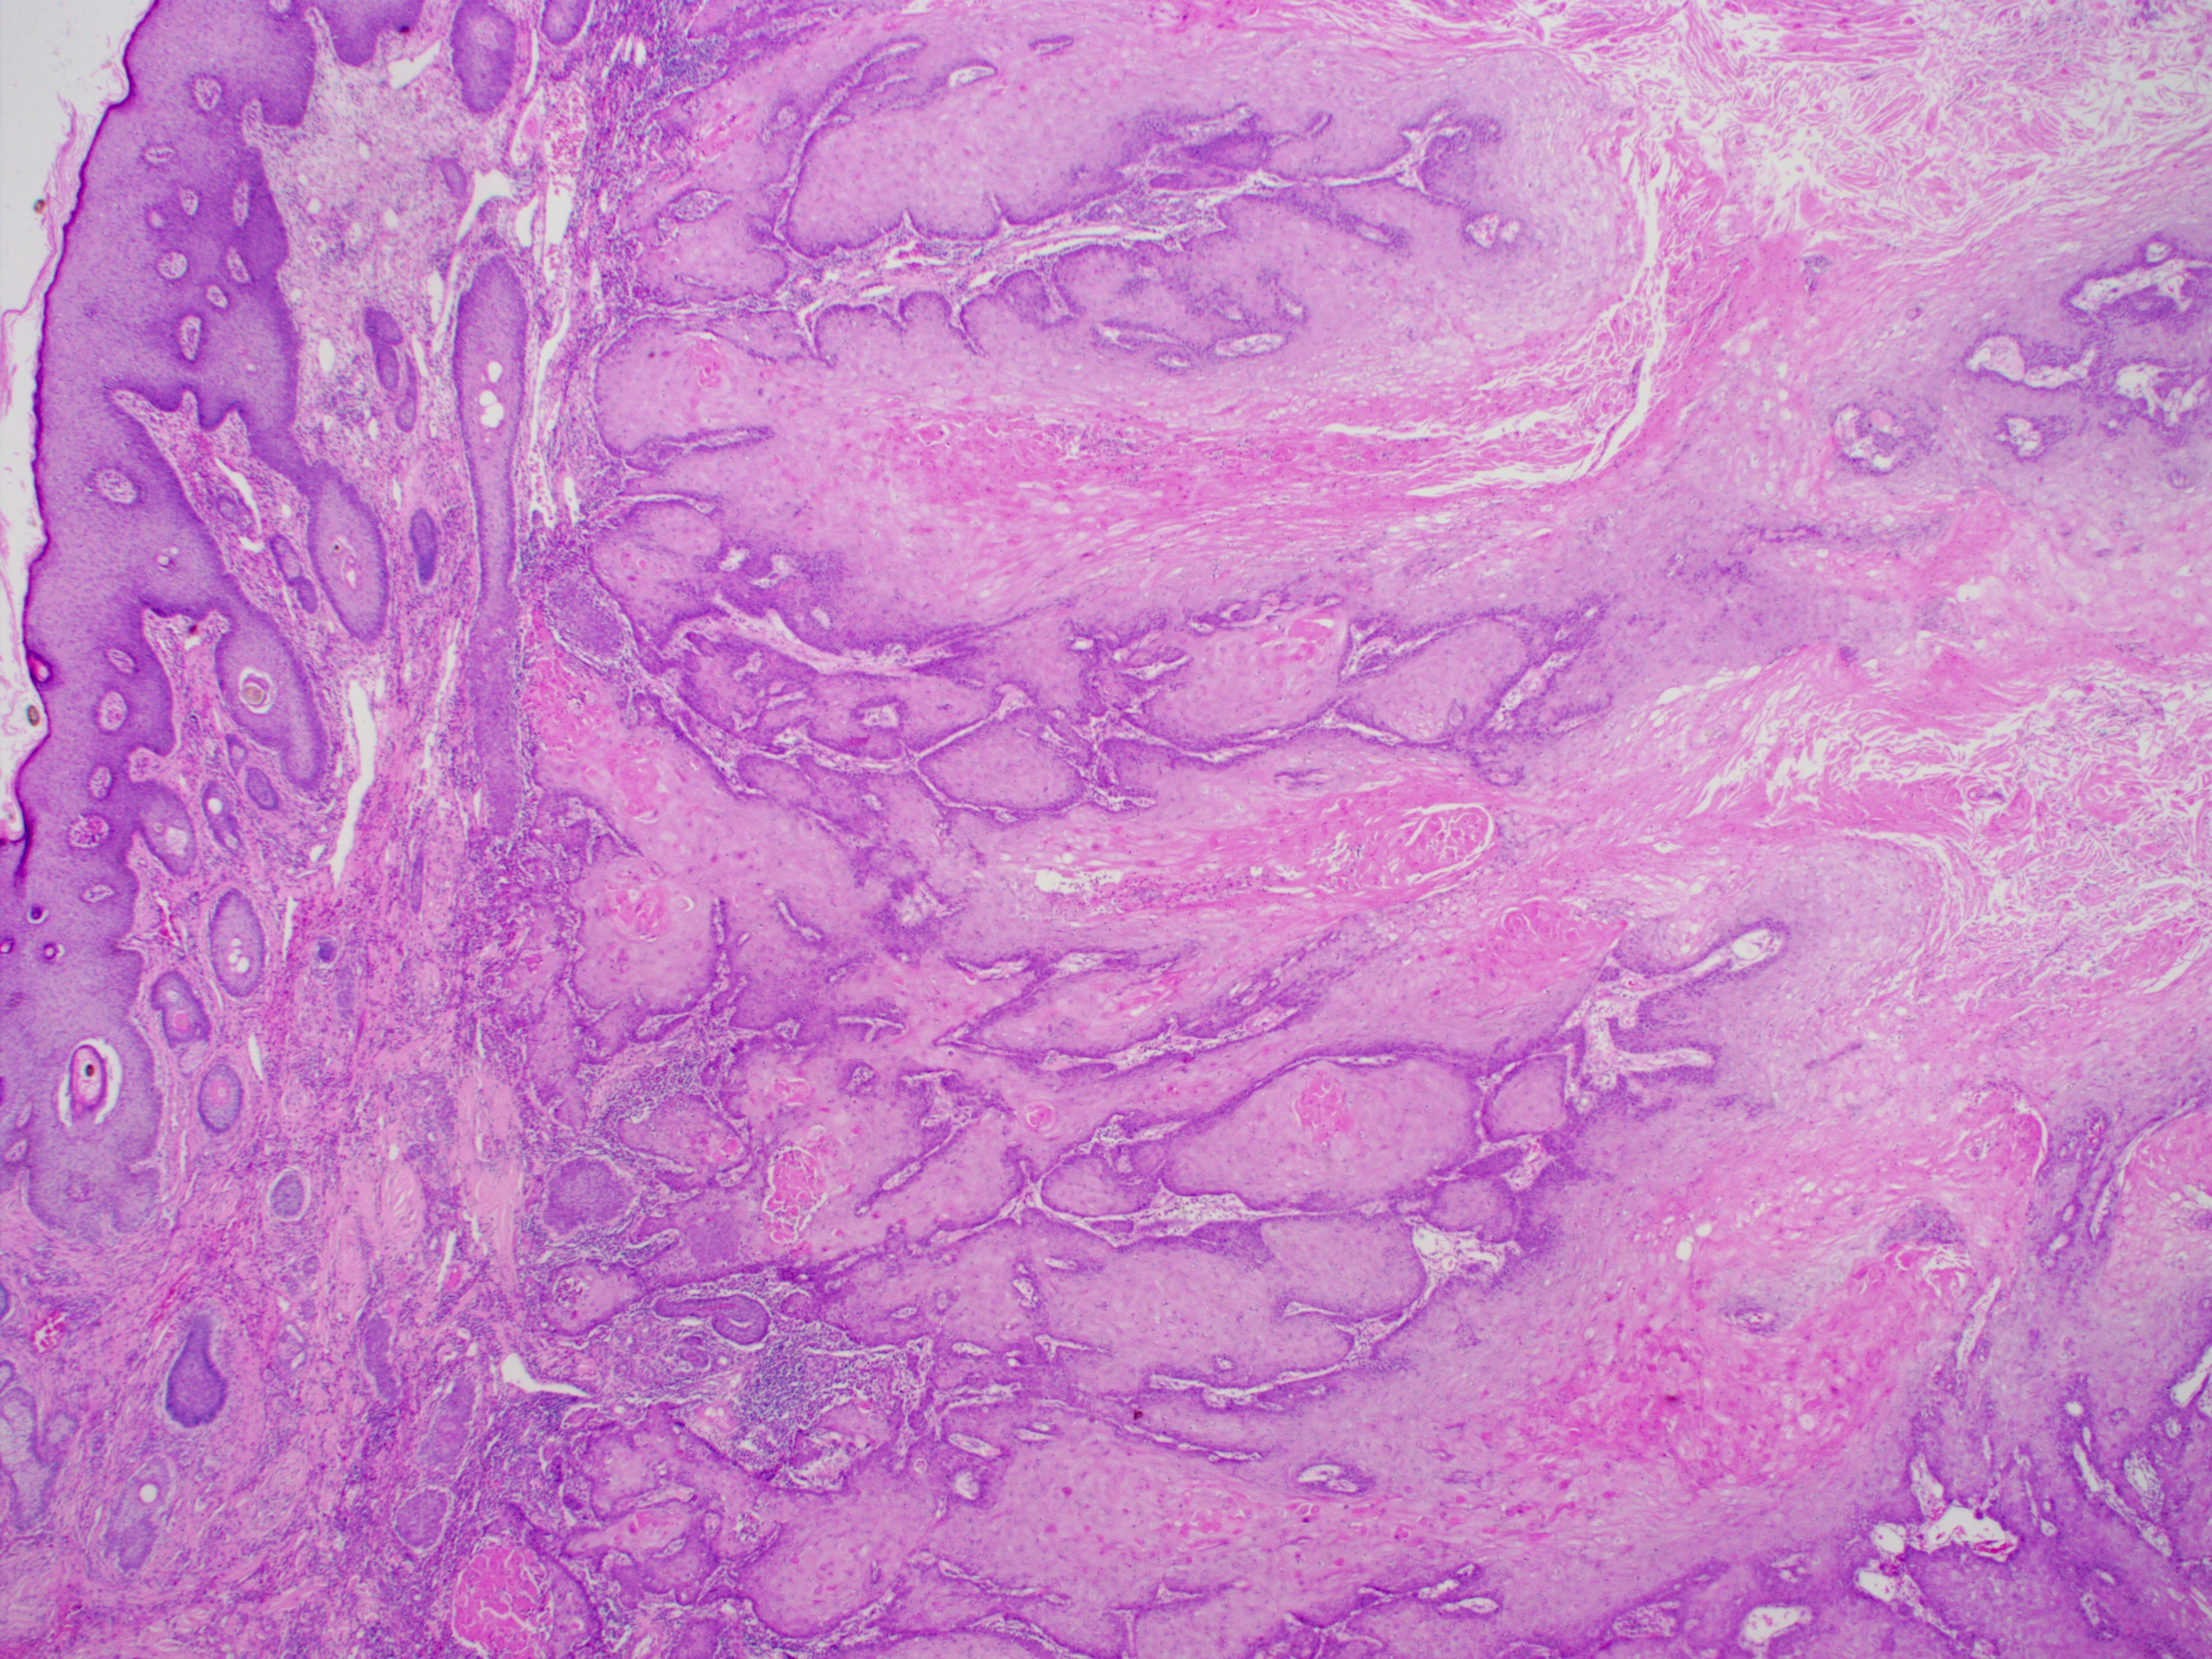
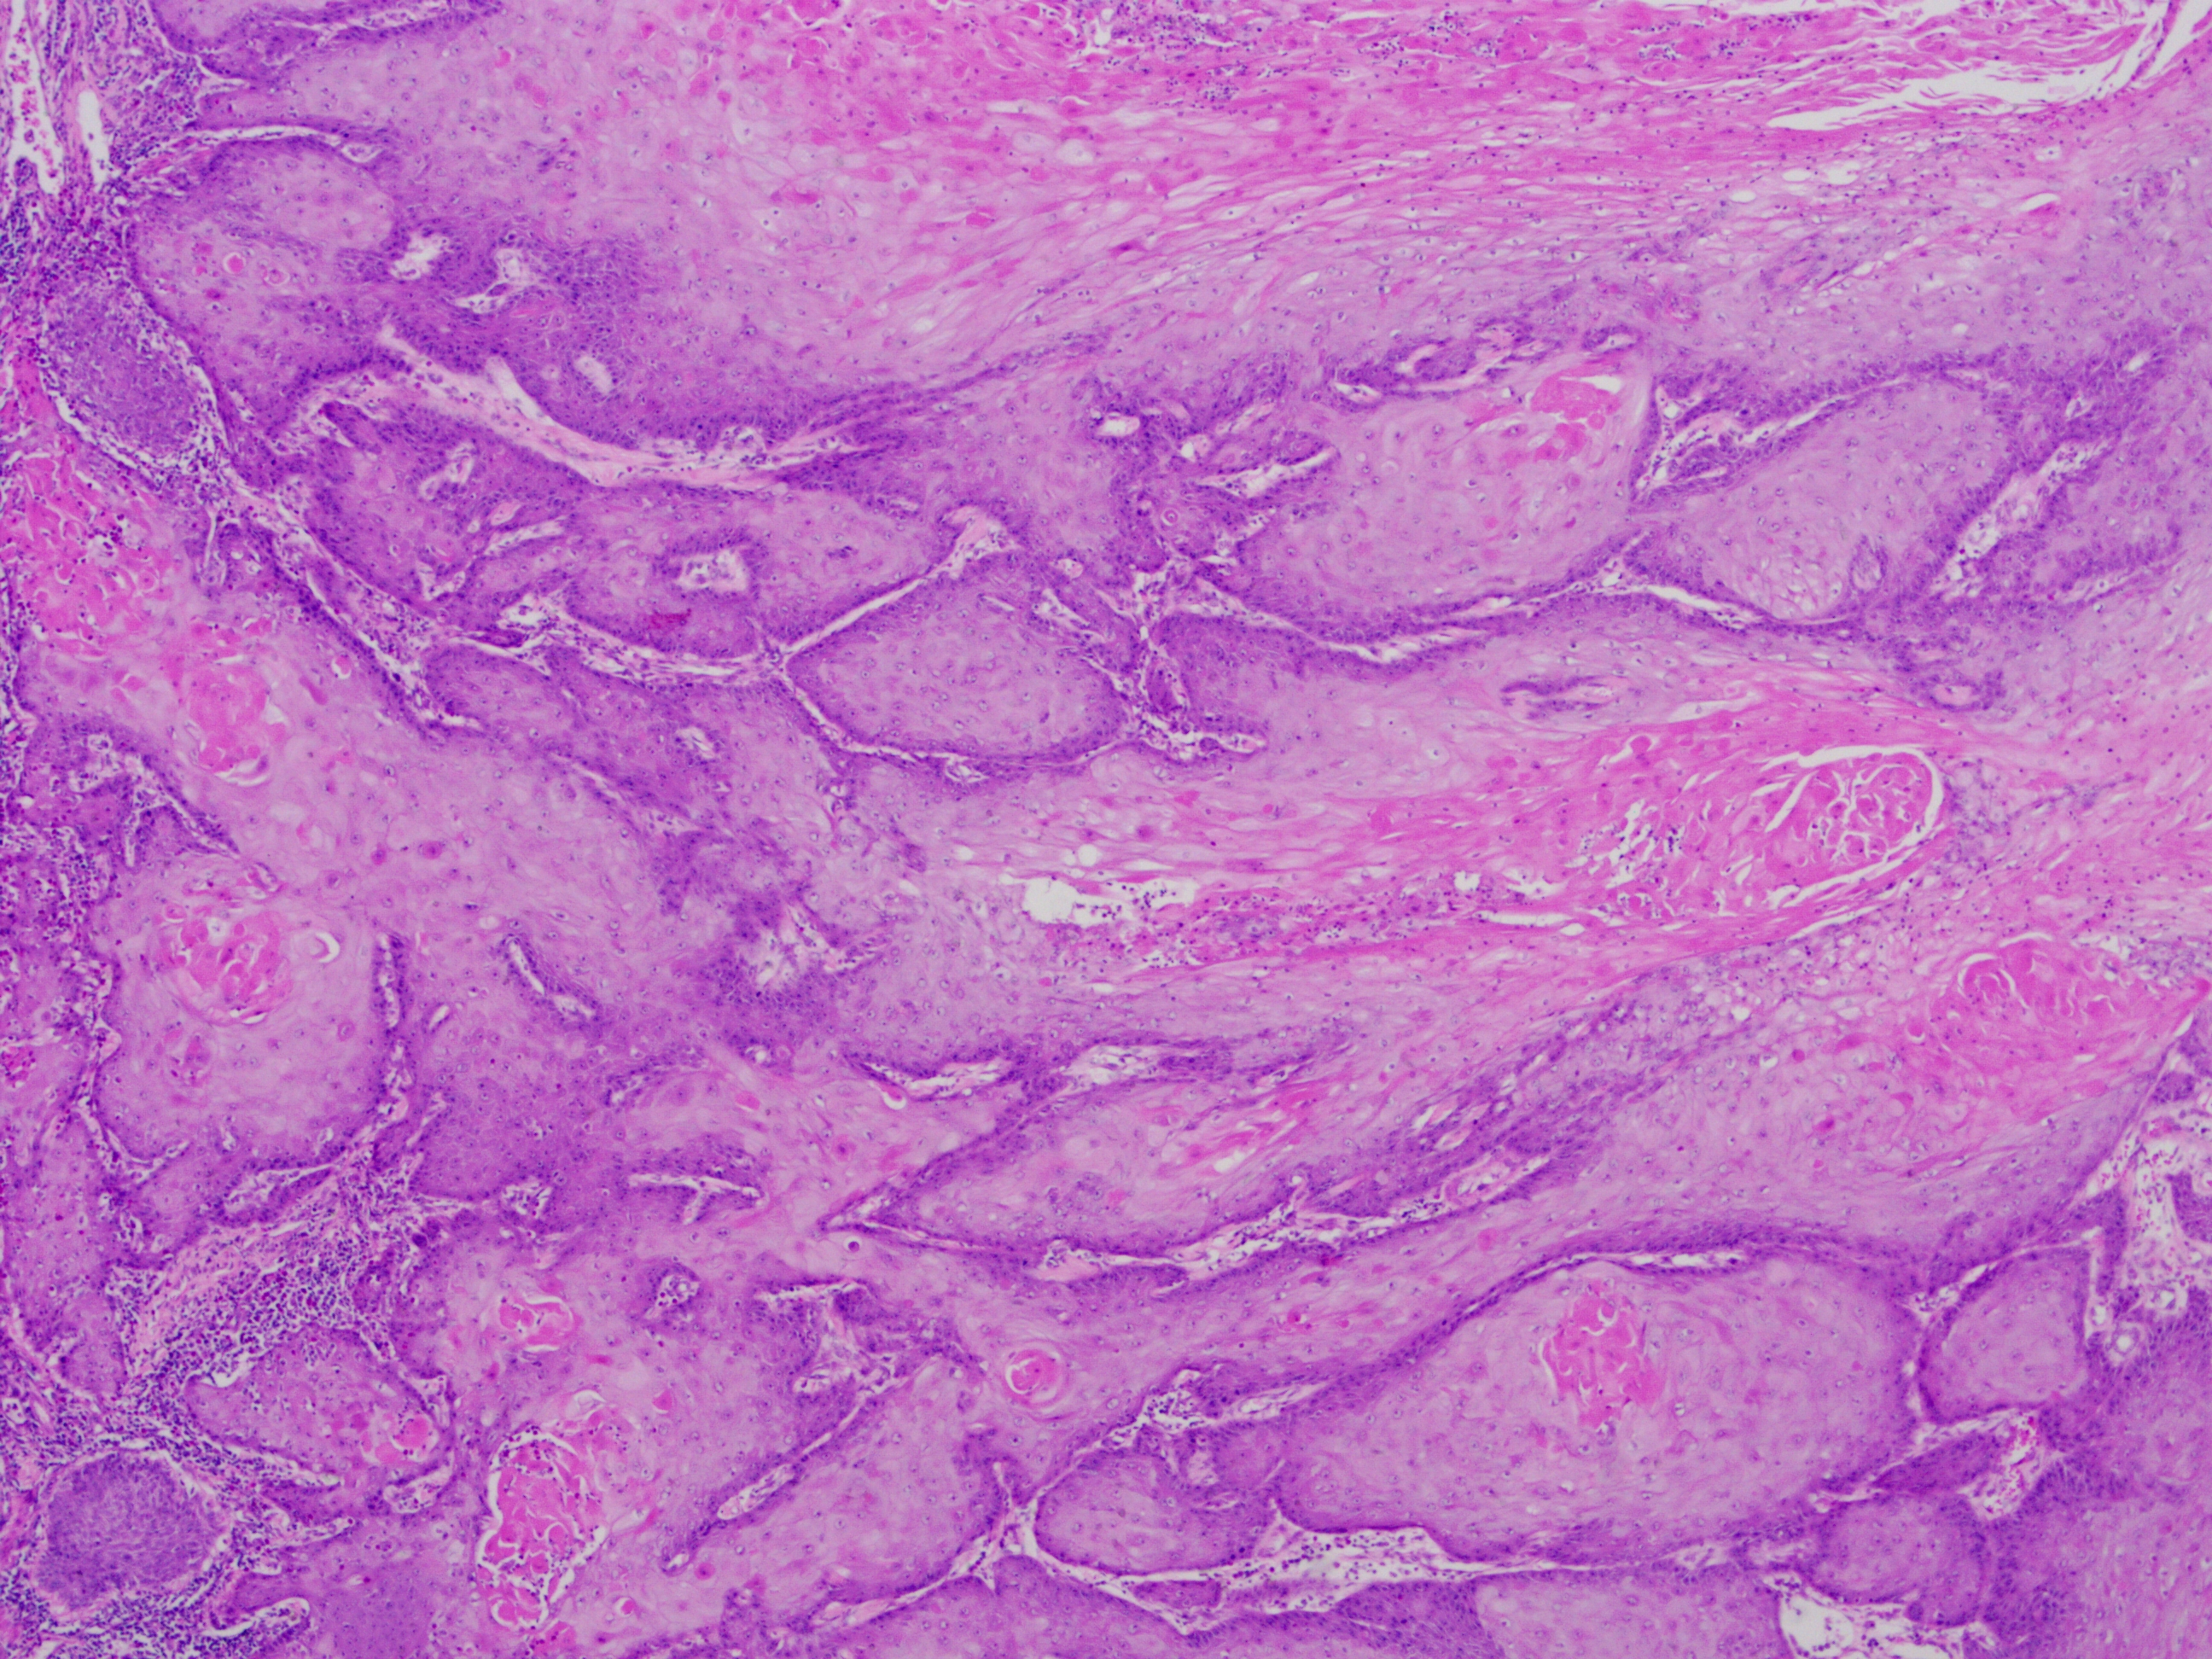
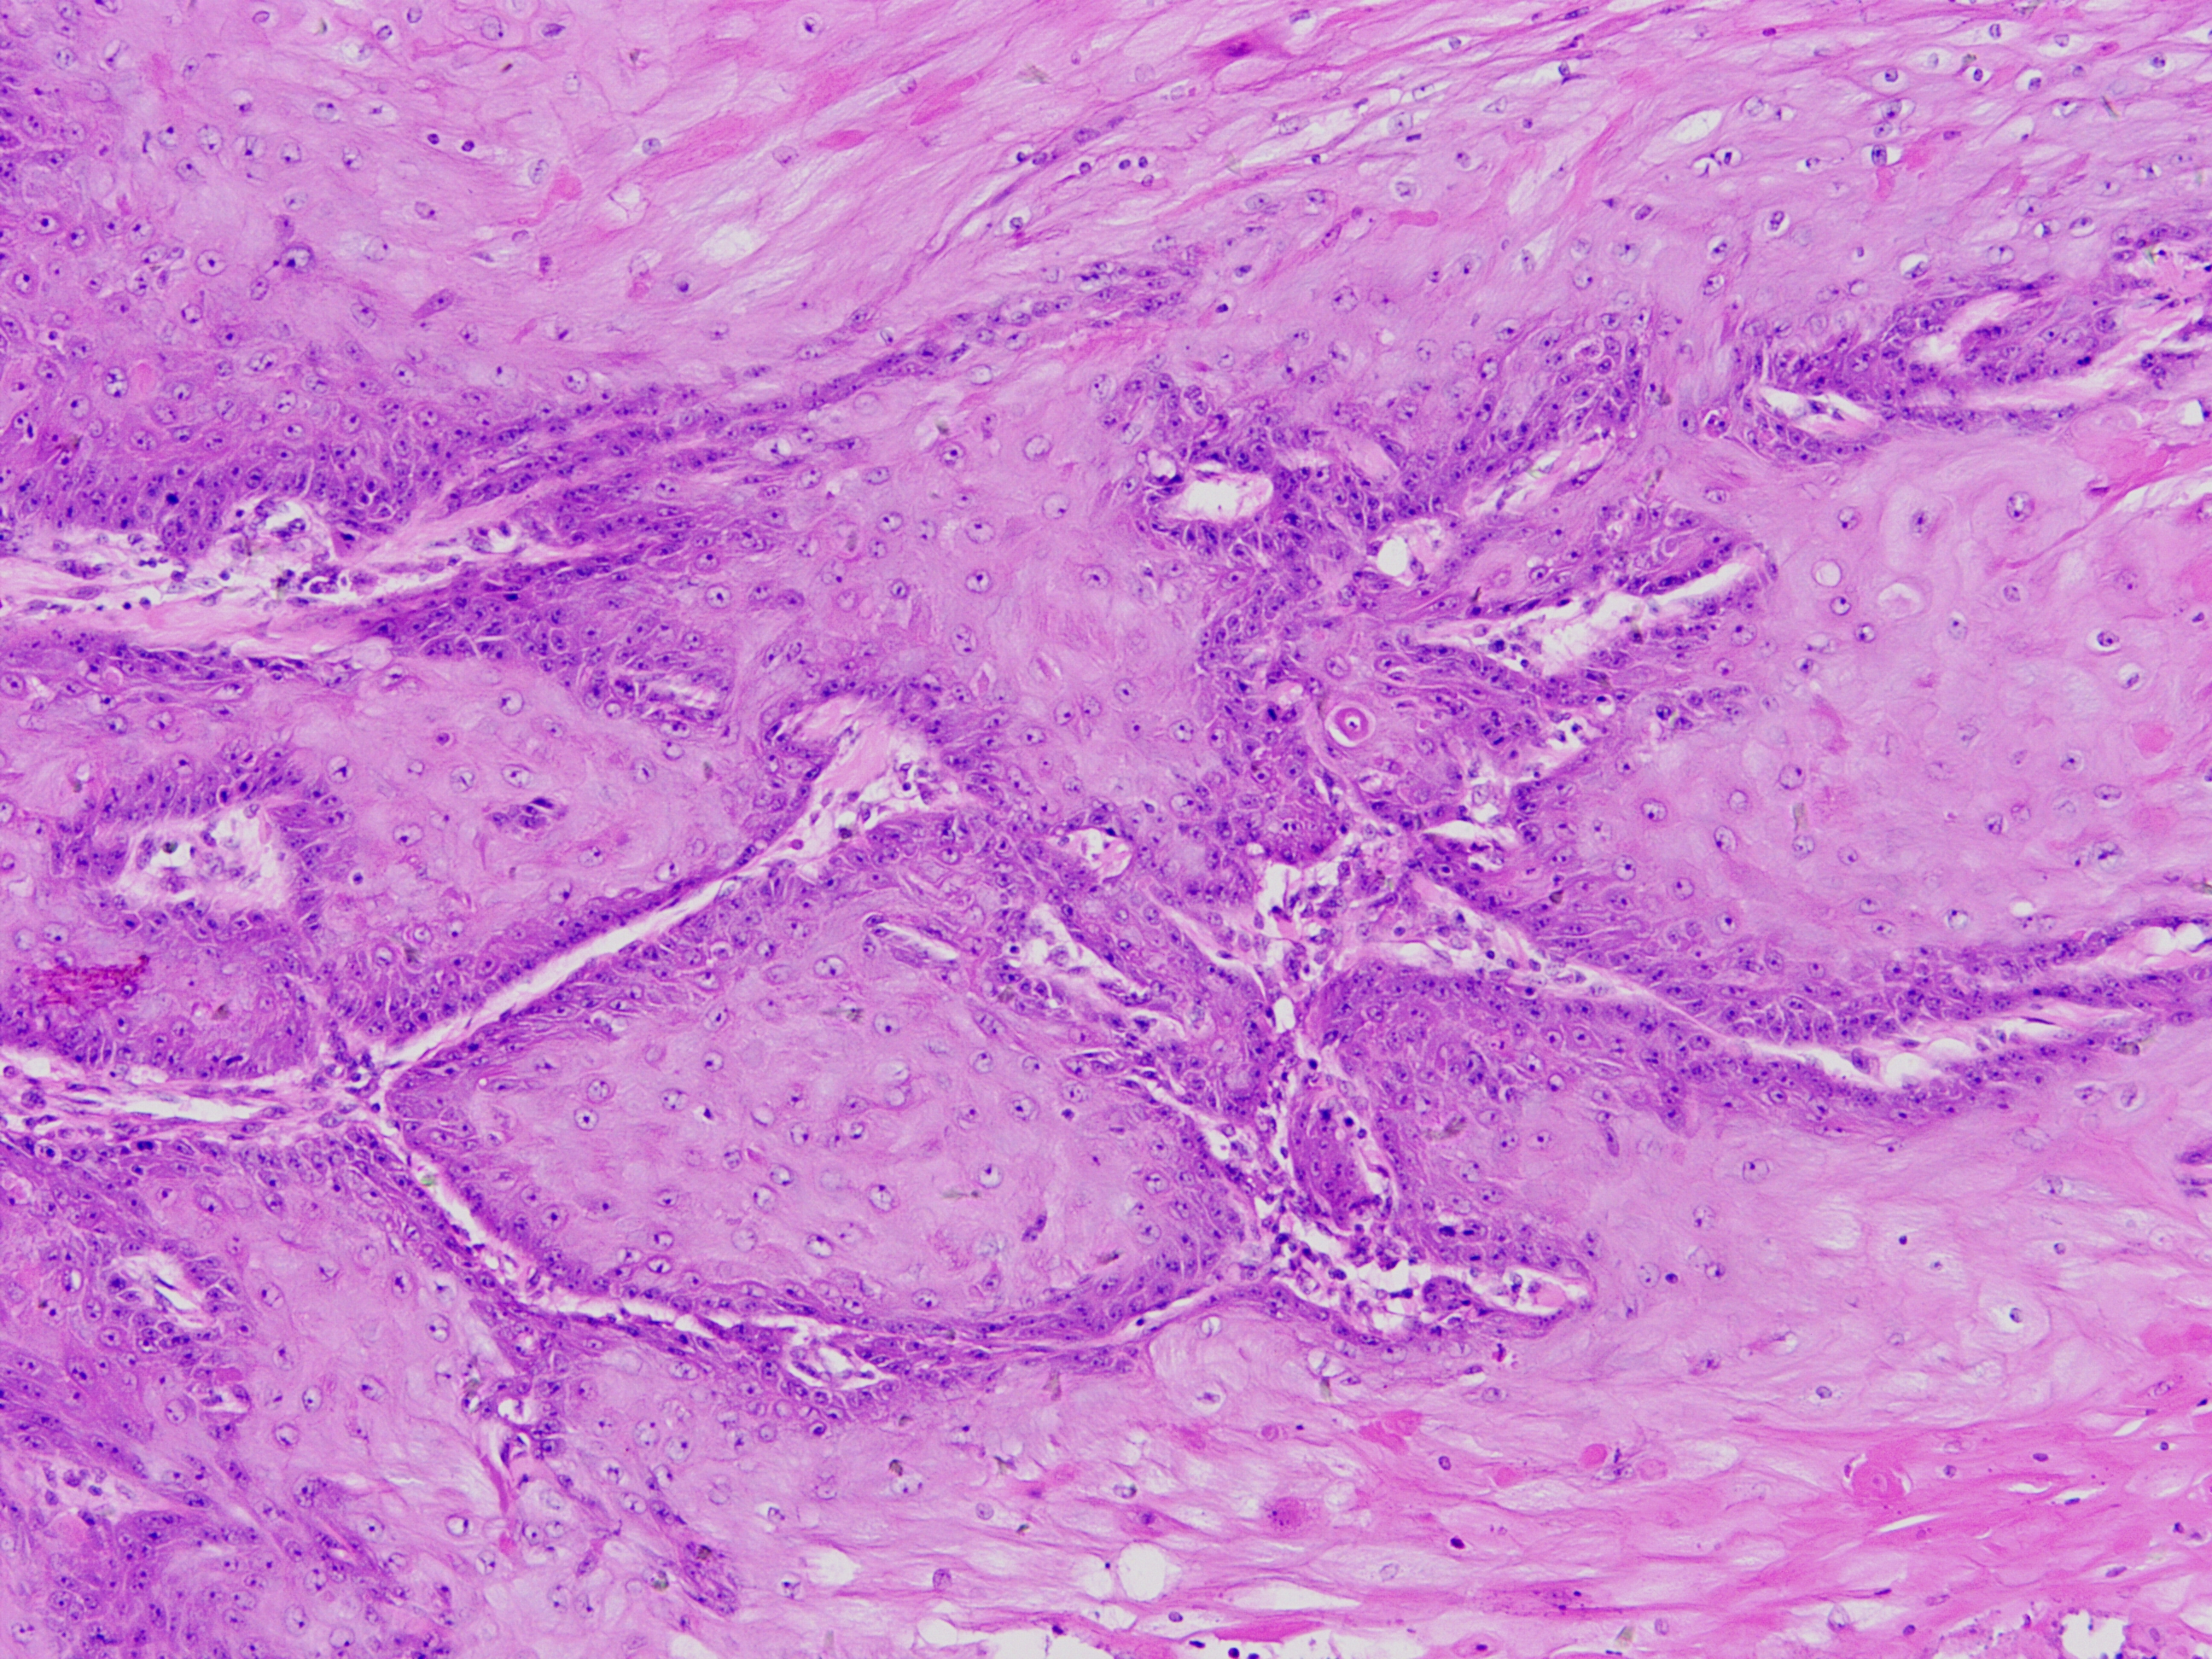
Histology of a lesion of the oral cavity or oropharynx (H&E). The pathologist photographed the lesion at ×20, ×40 and ×100, in that order.
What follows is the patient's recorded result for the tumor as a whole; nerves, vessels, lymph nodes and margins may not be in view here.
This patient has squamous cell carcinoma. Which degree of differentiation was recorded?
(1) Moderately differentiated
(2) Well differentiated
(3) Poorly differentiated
Well differentiated (option 2).
The record shows no vascular invasion or perineural invasion. The resection margin was clear of tumor.